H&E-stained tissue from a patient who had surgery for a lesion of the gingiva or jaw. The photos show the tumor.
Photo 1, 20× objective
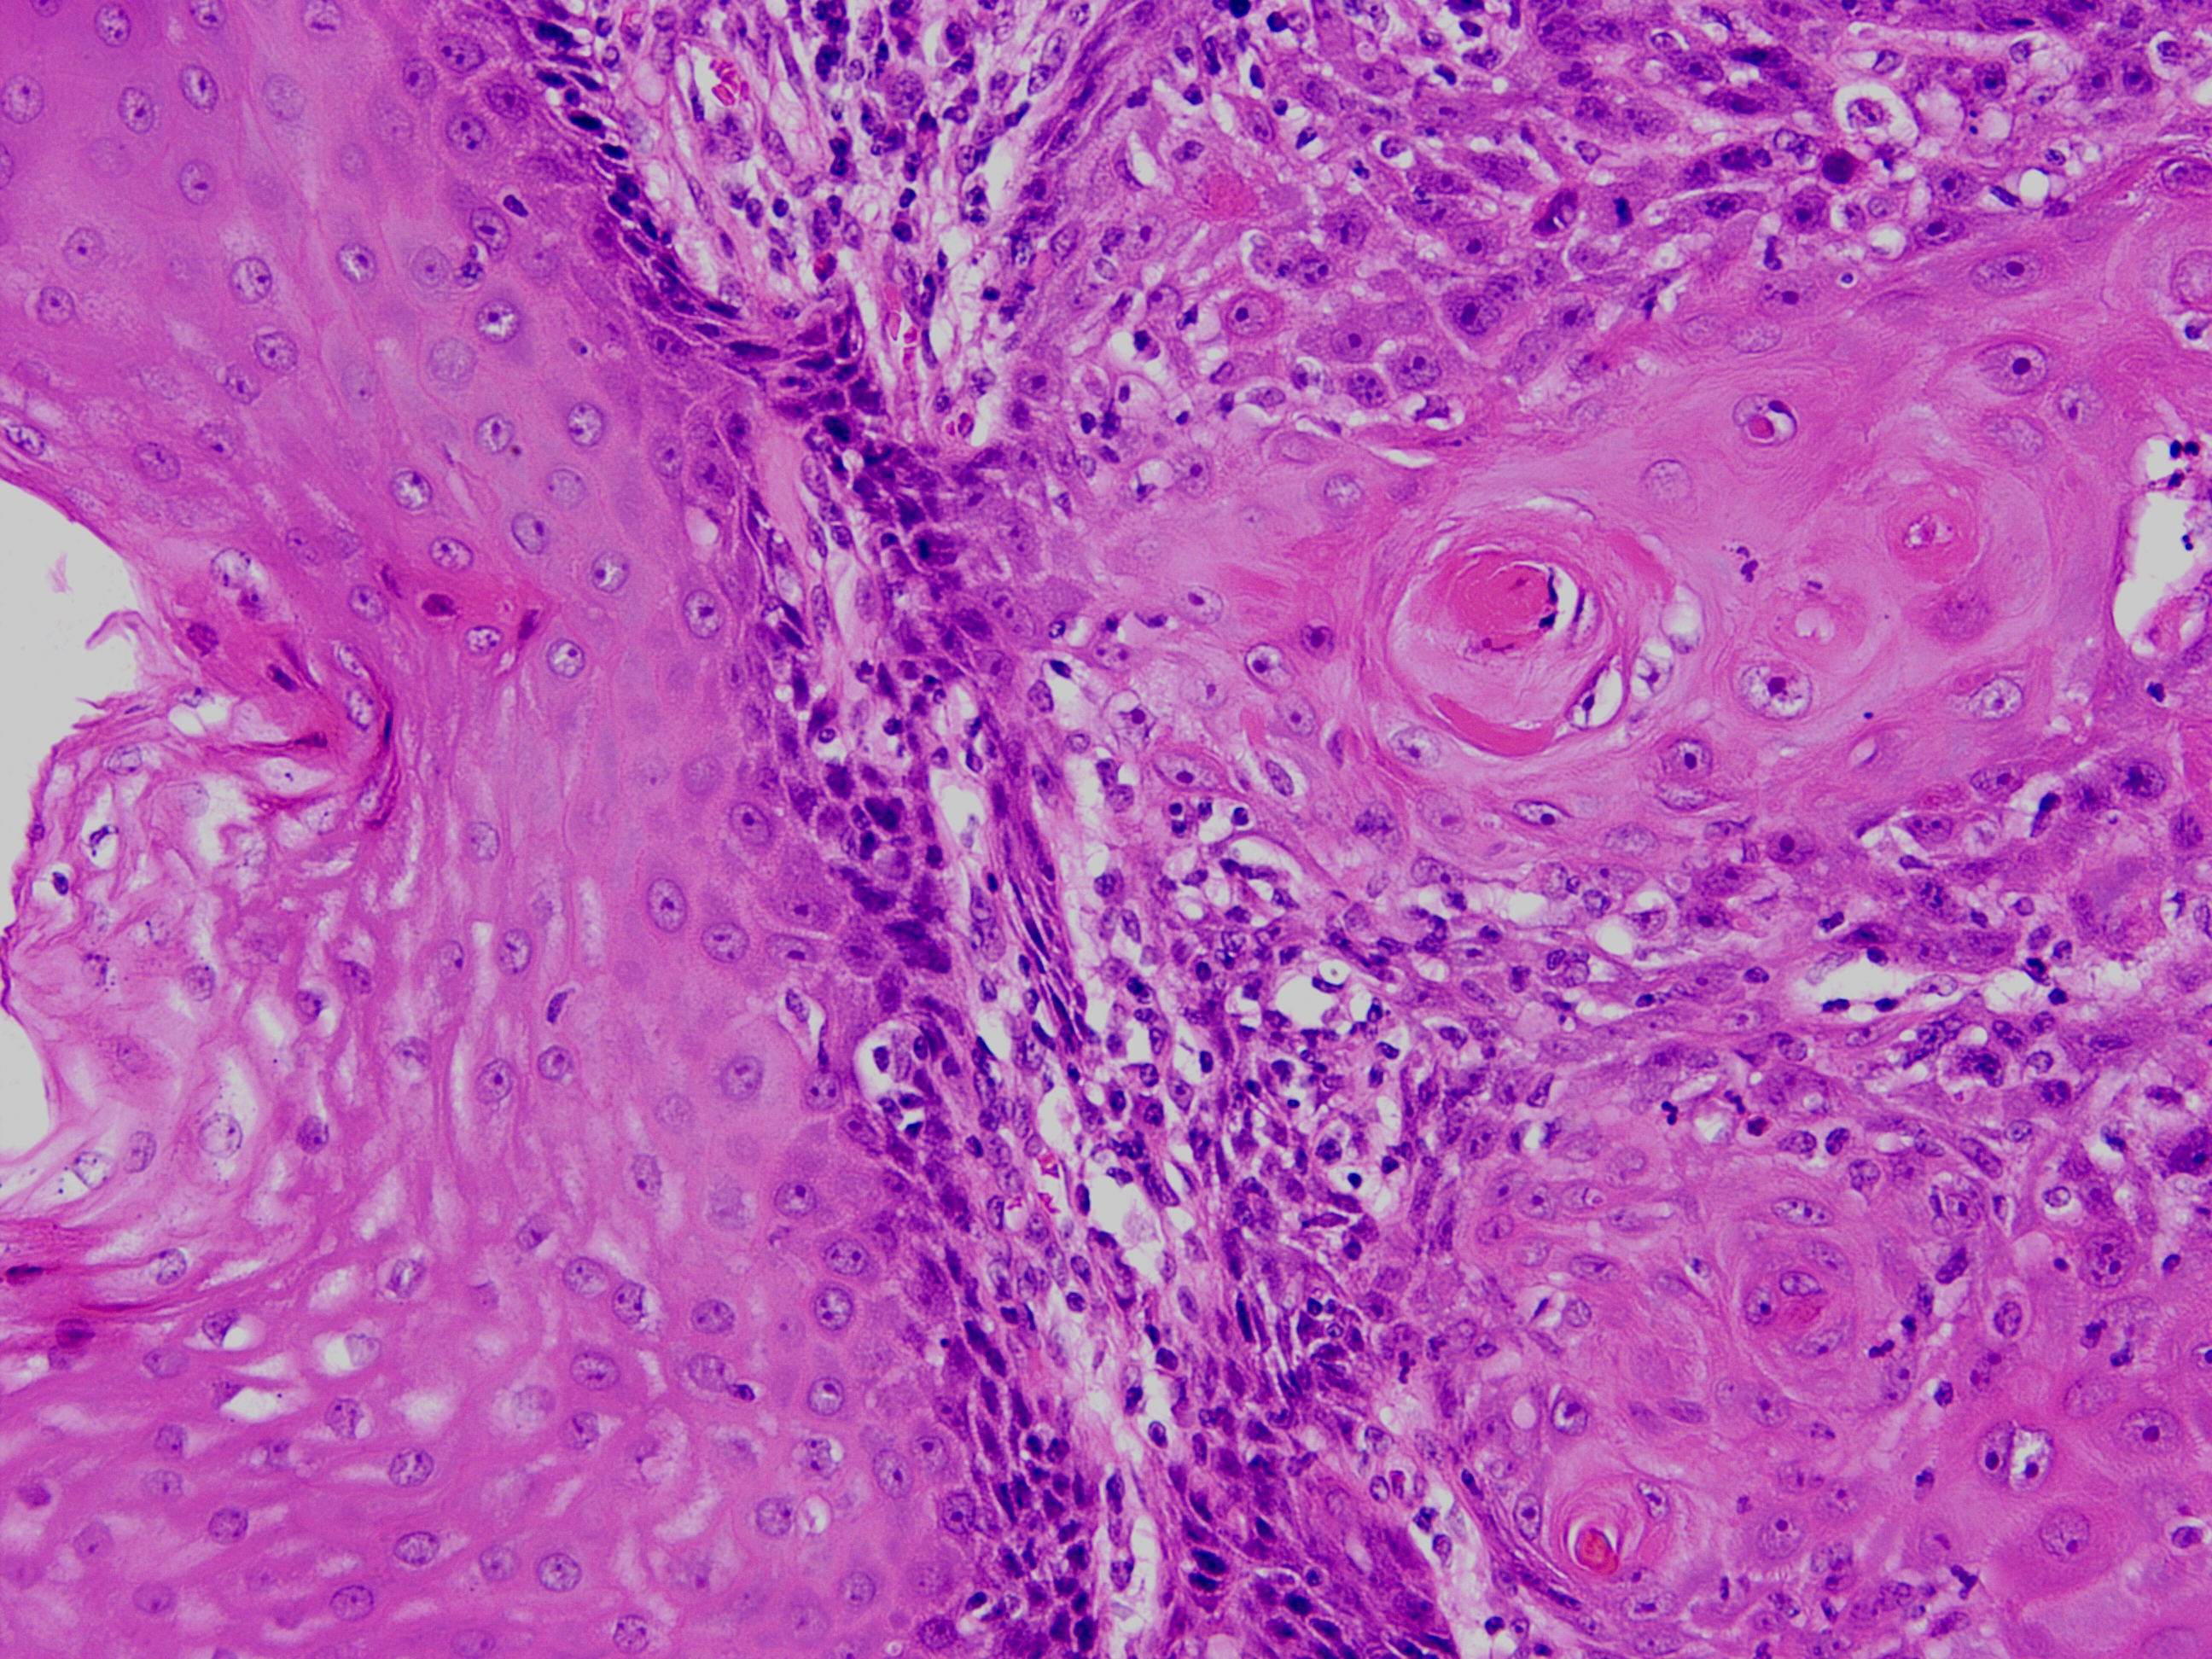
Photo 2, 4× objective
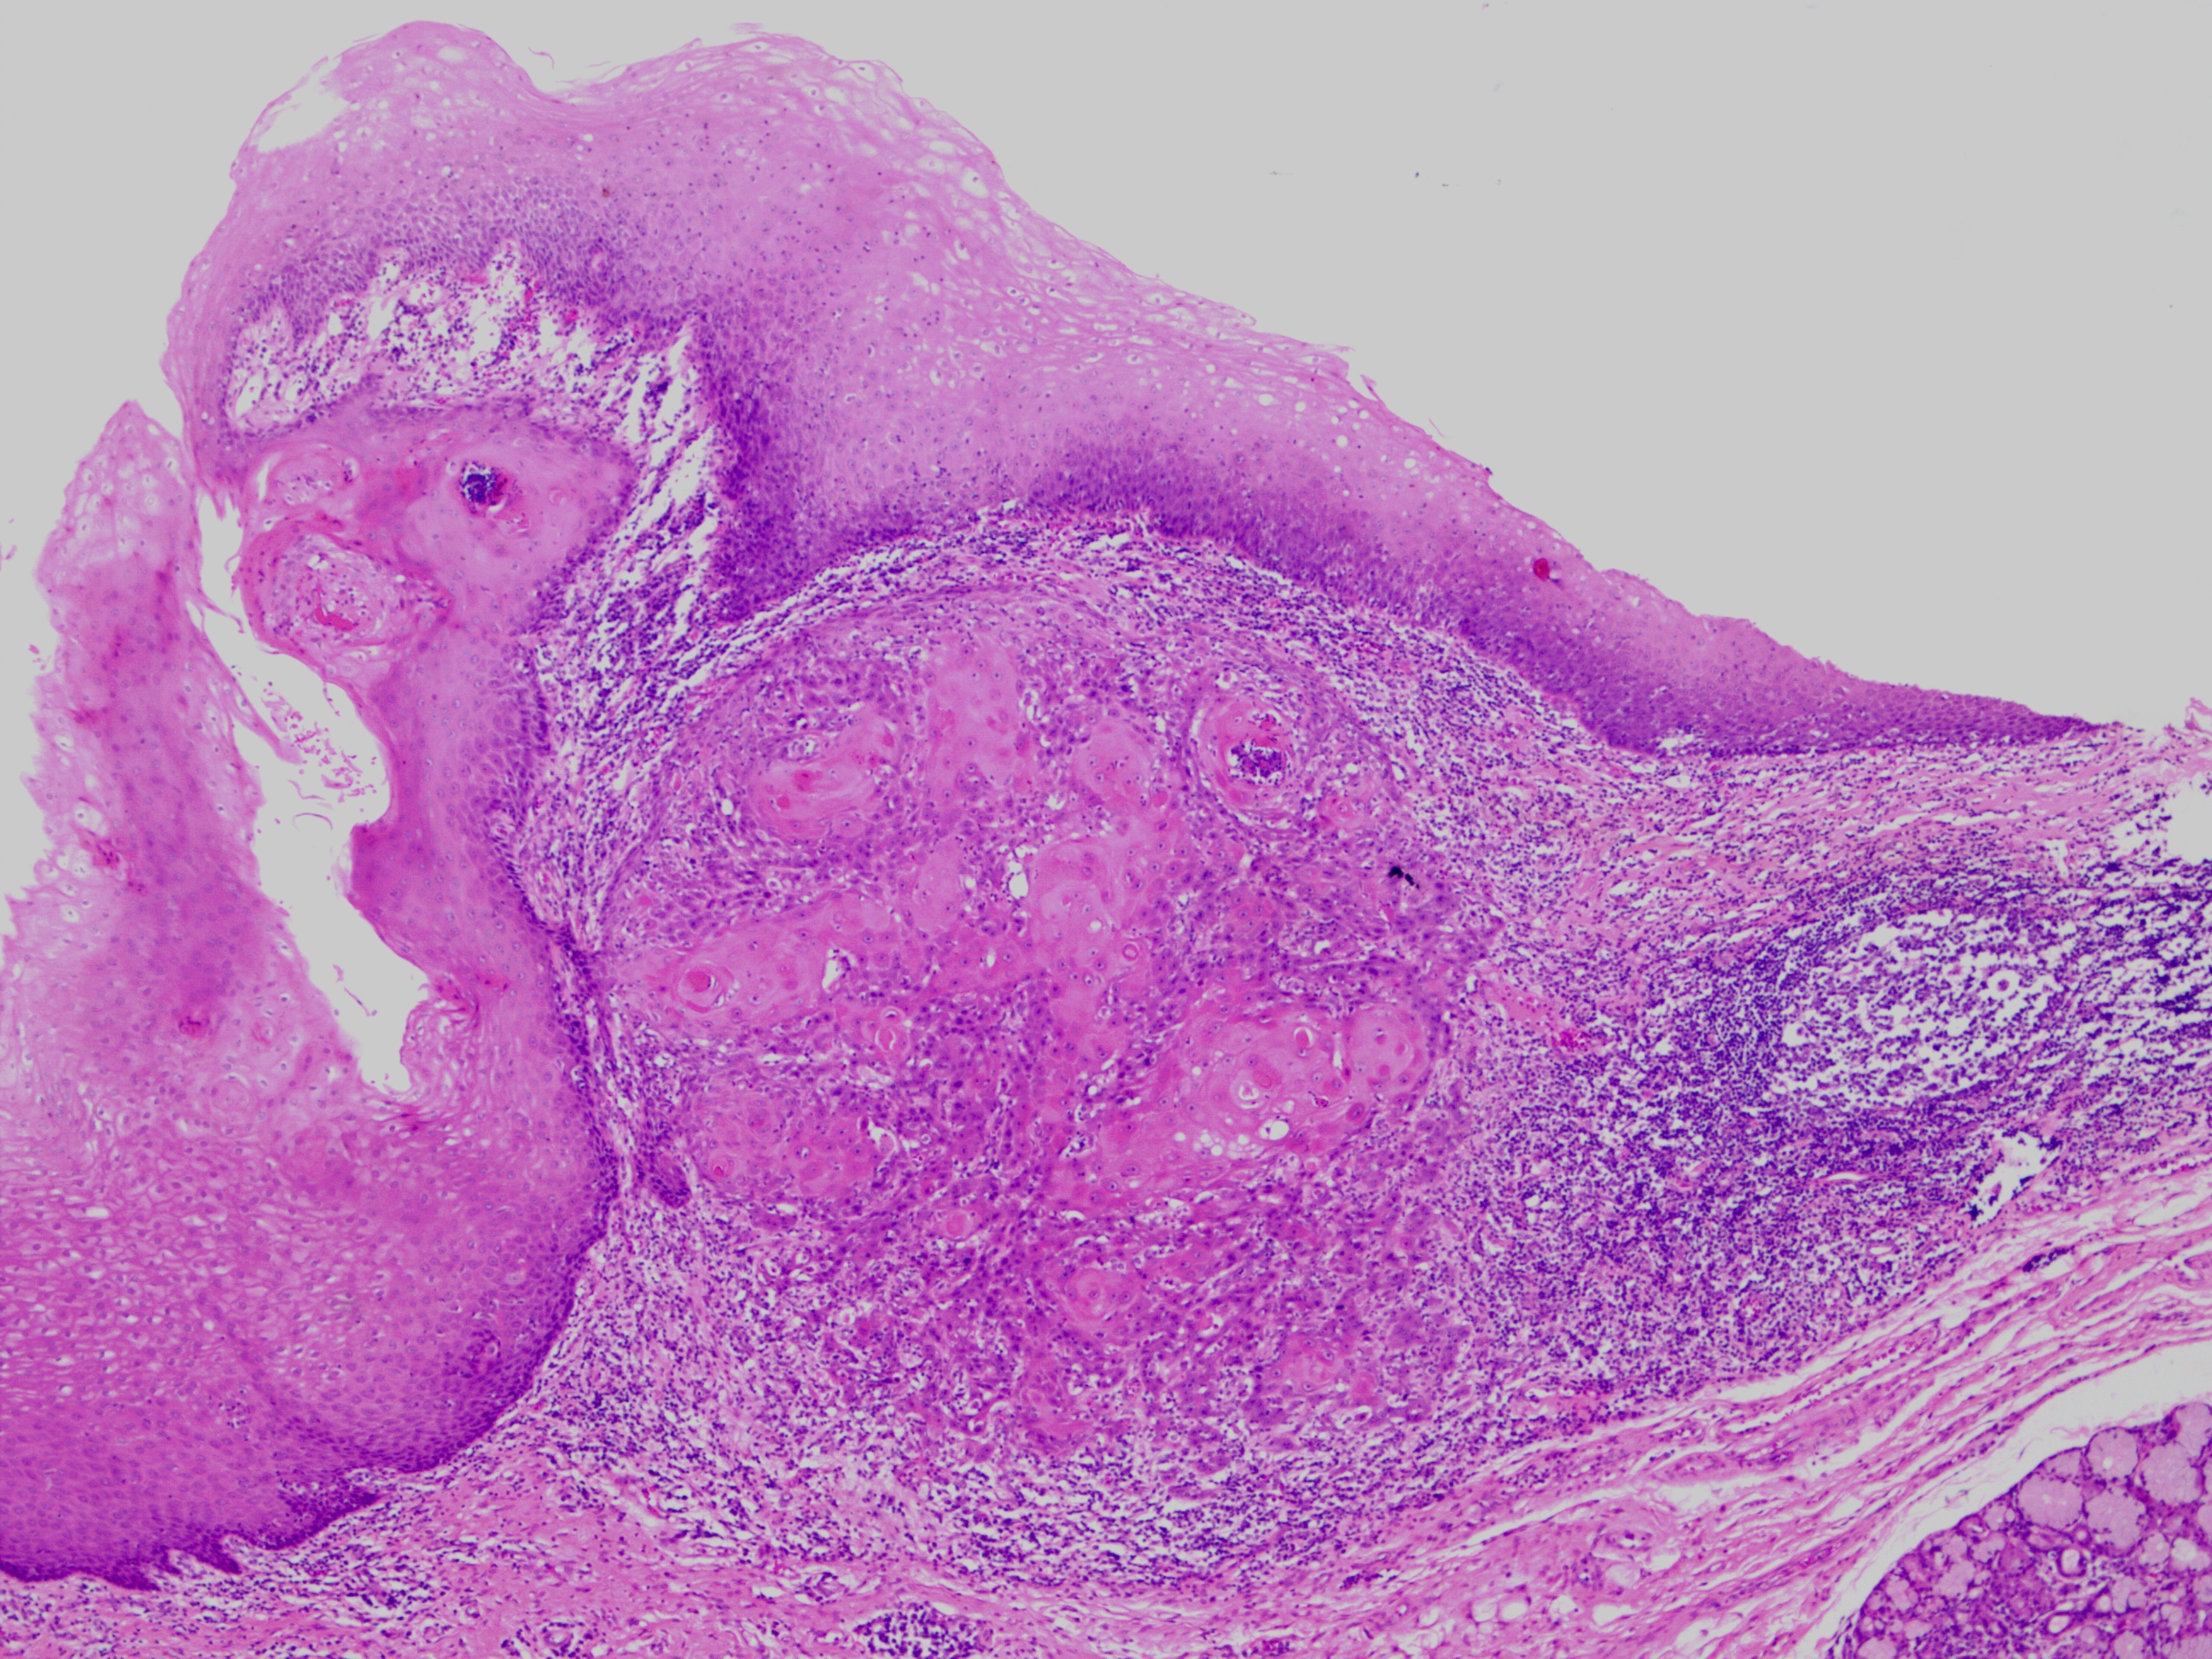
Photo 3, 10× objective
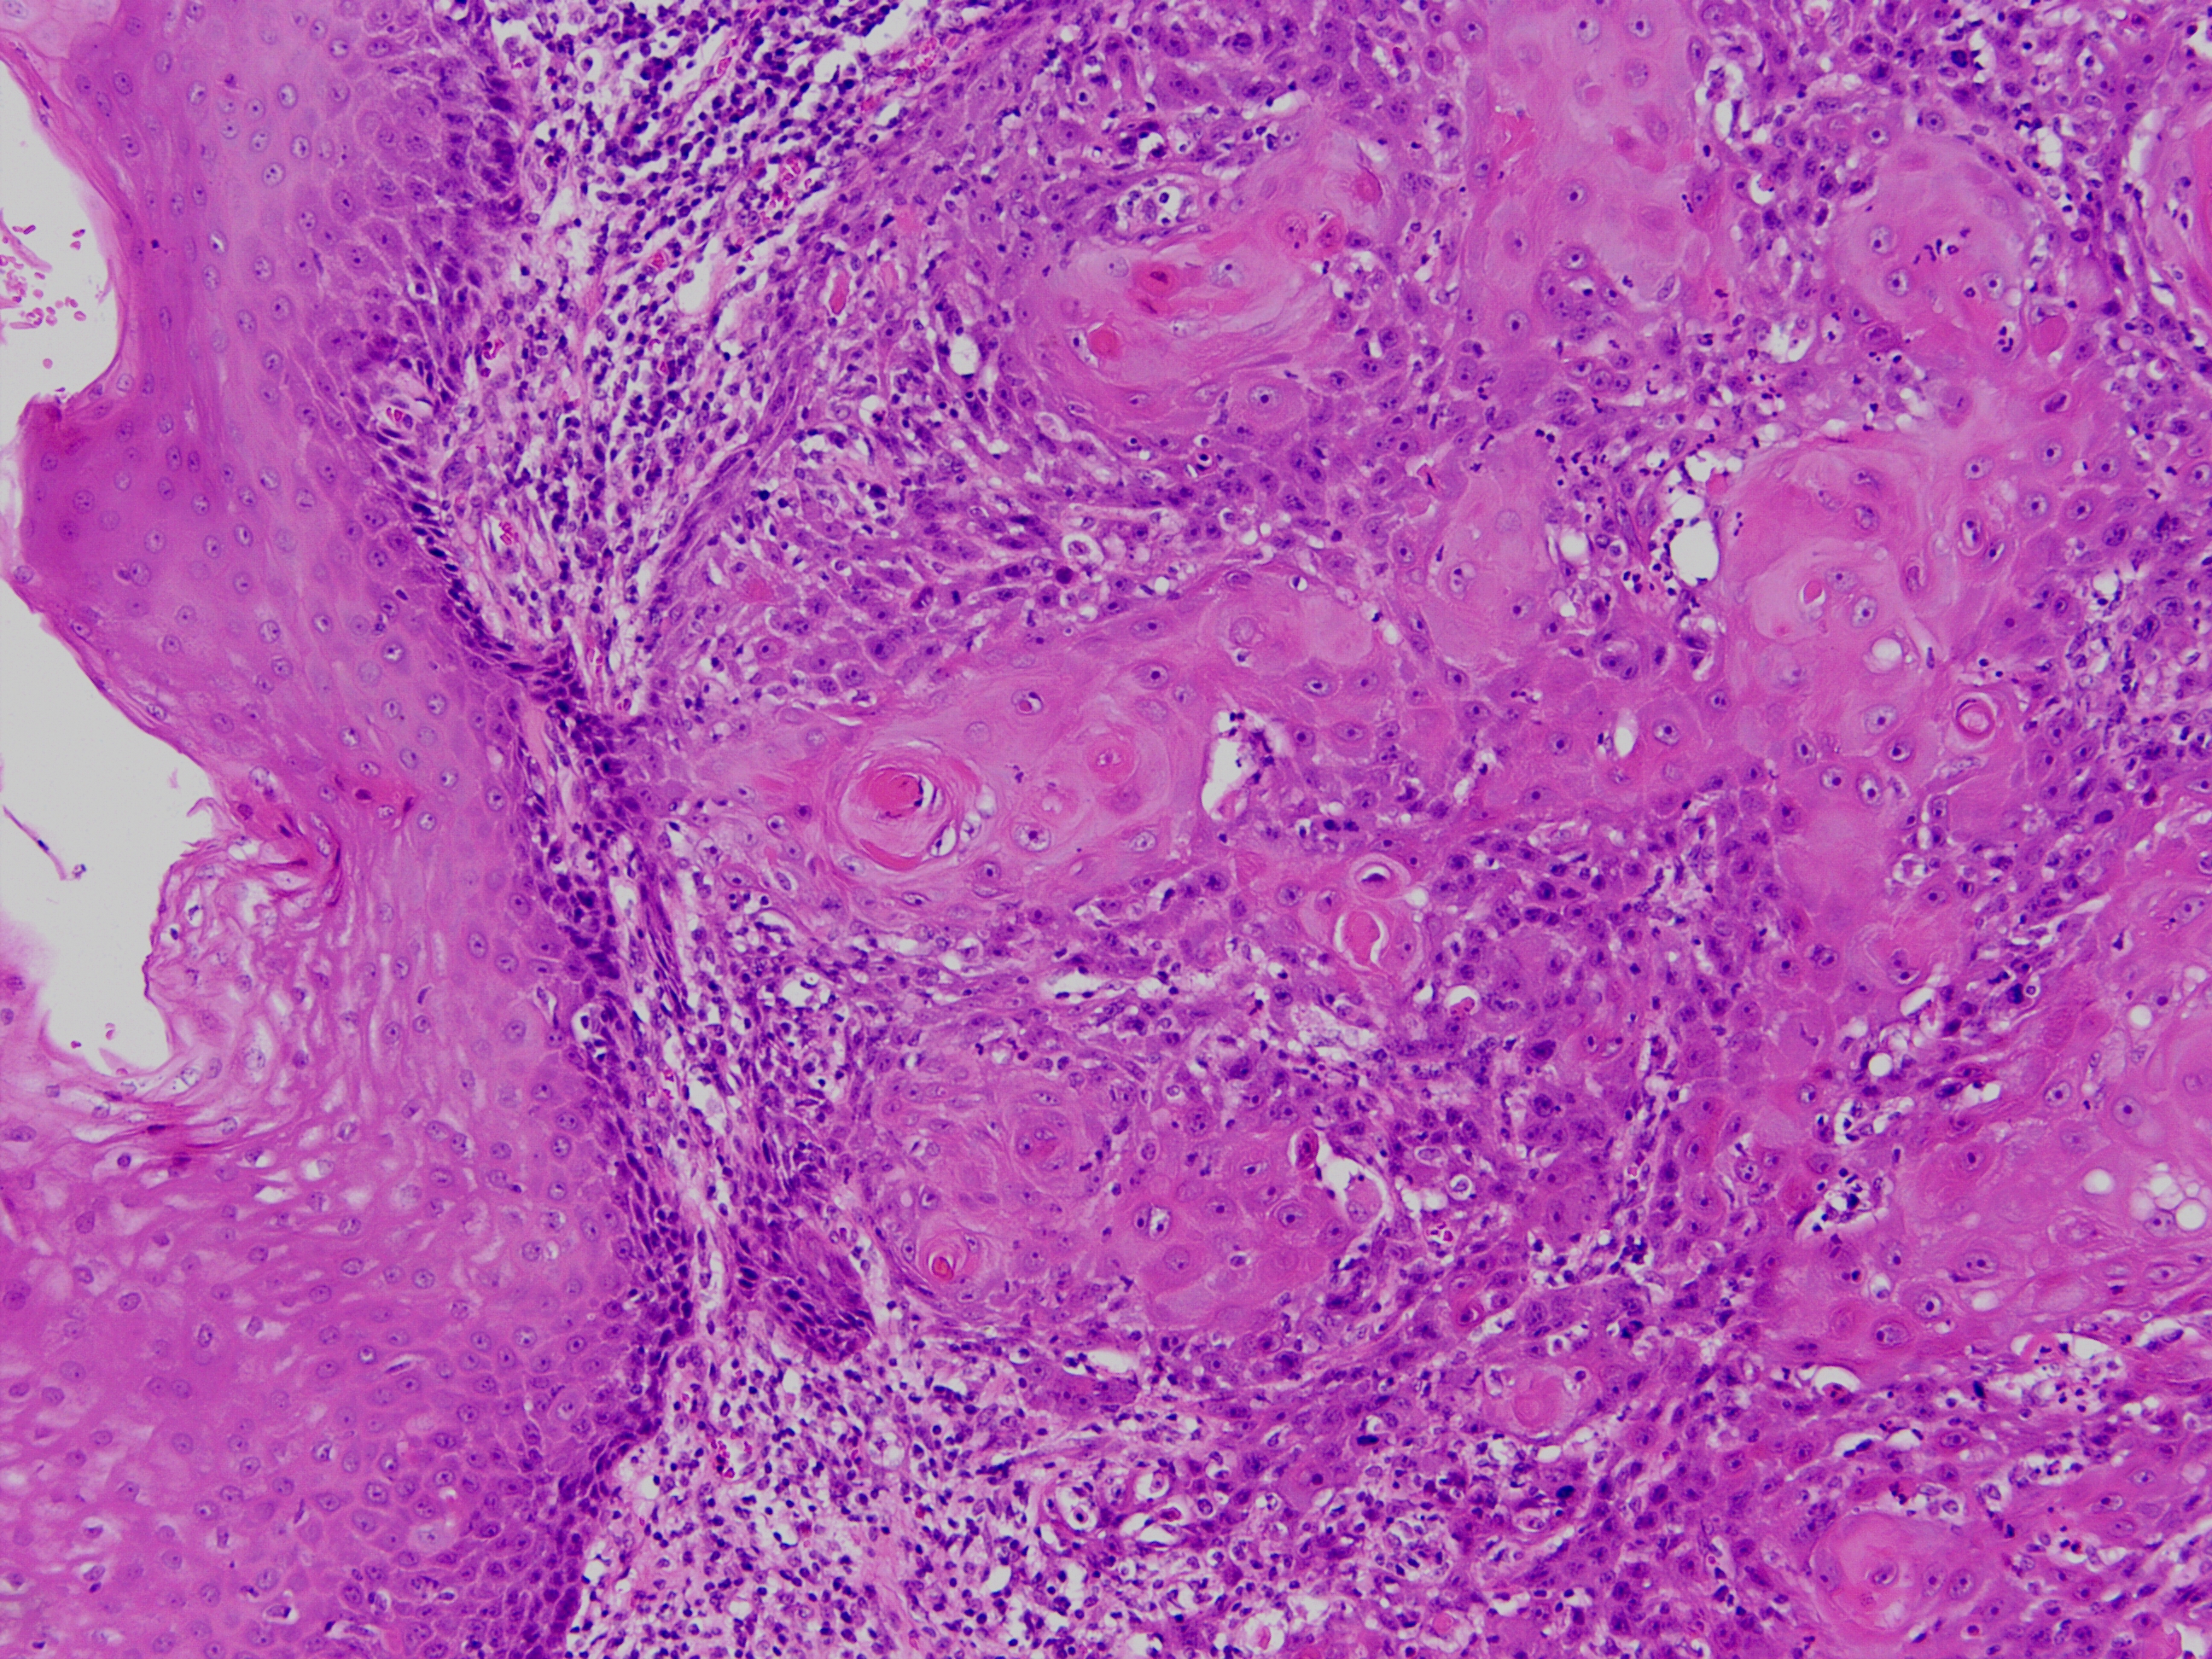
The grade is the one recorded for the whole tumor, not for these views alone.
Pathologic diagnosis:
Squamous cell carcinoma, moderately differentiated.